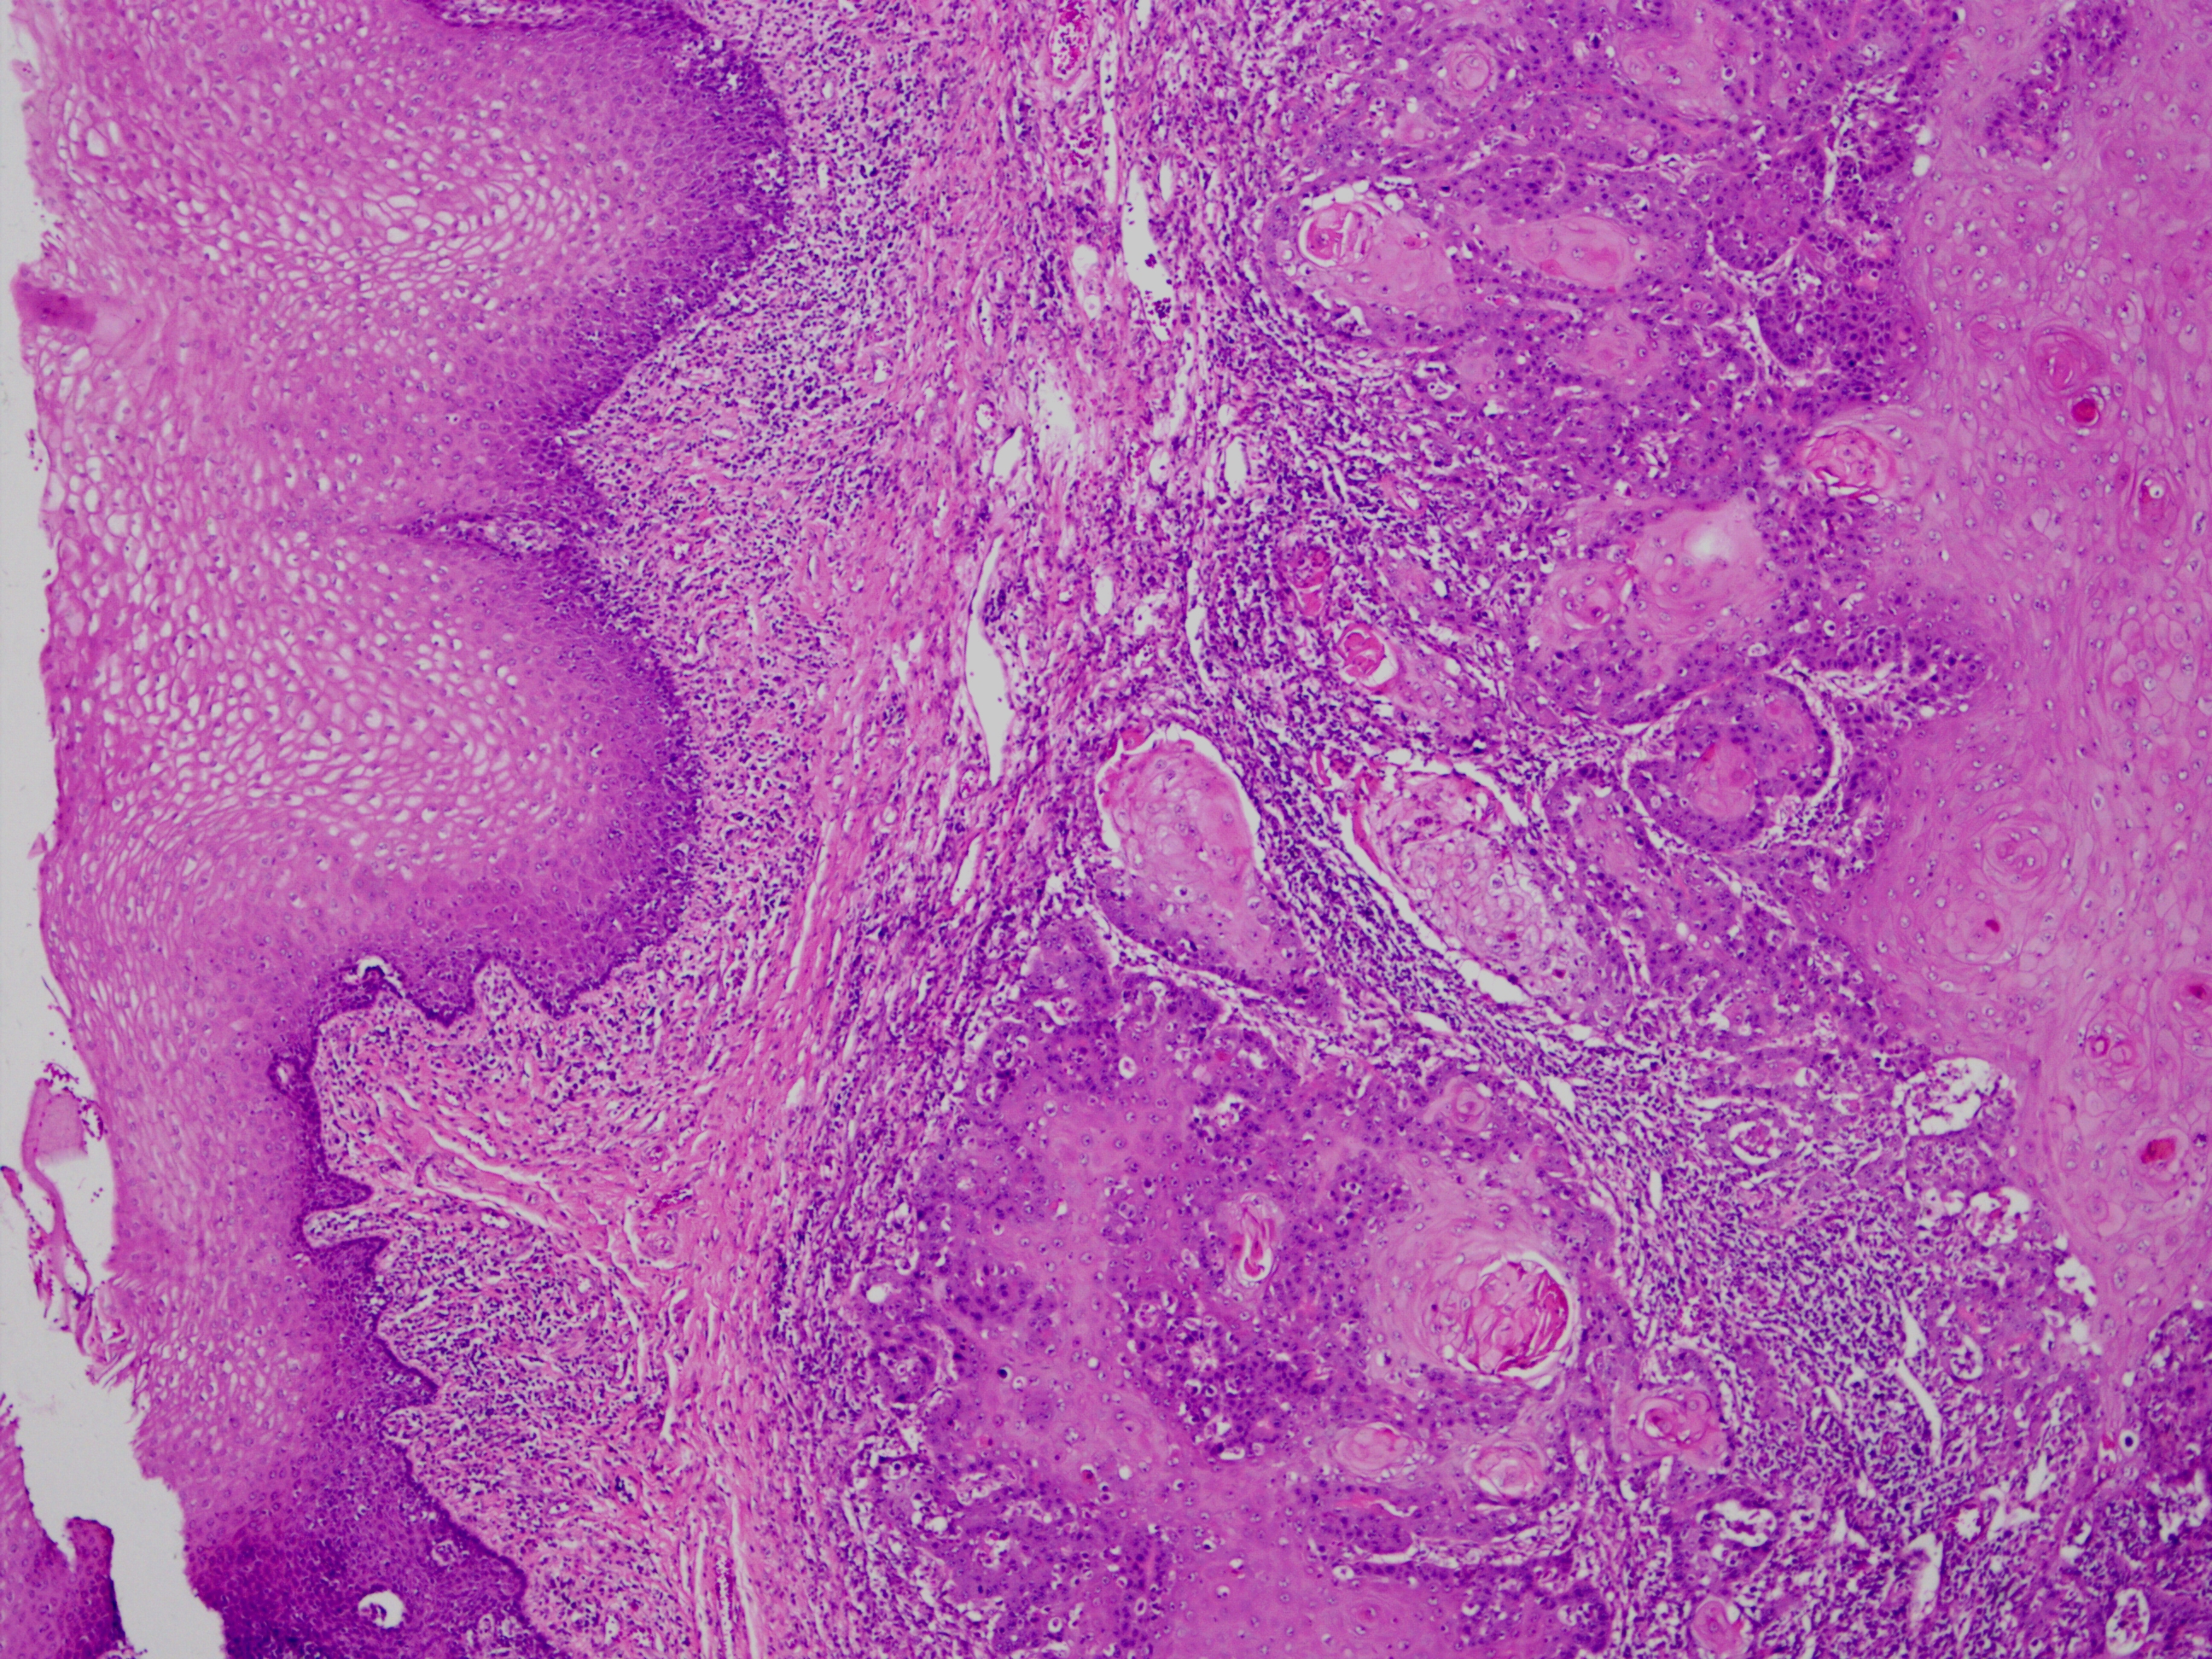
(H&E, ×40)
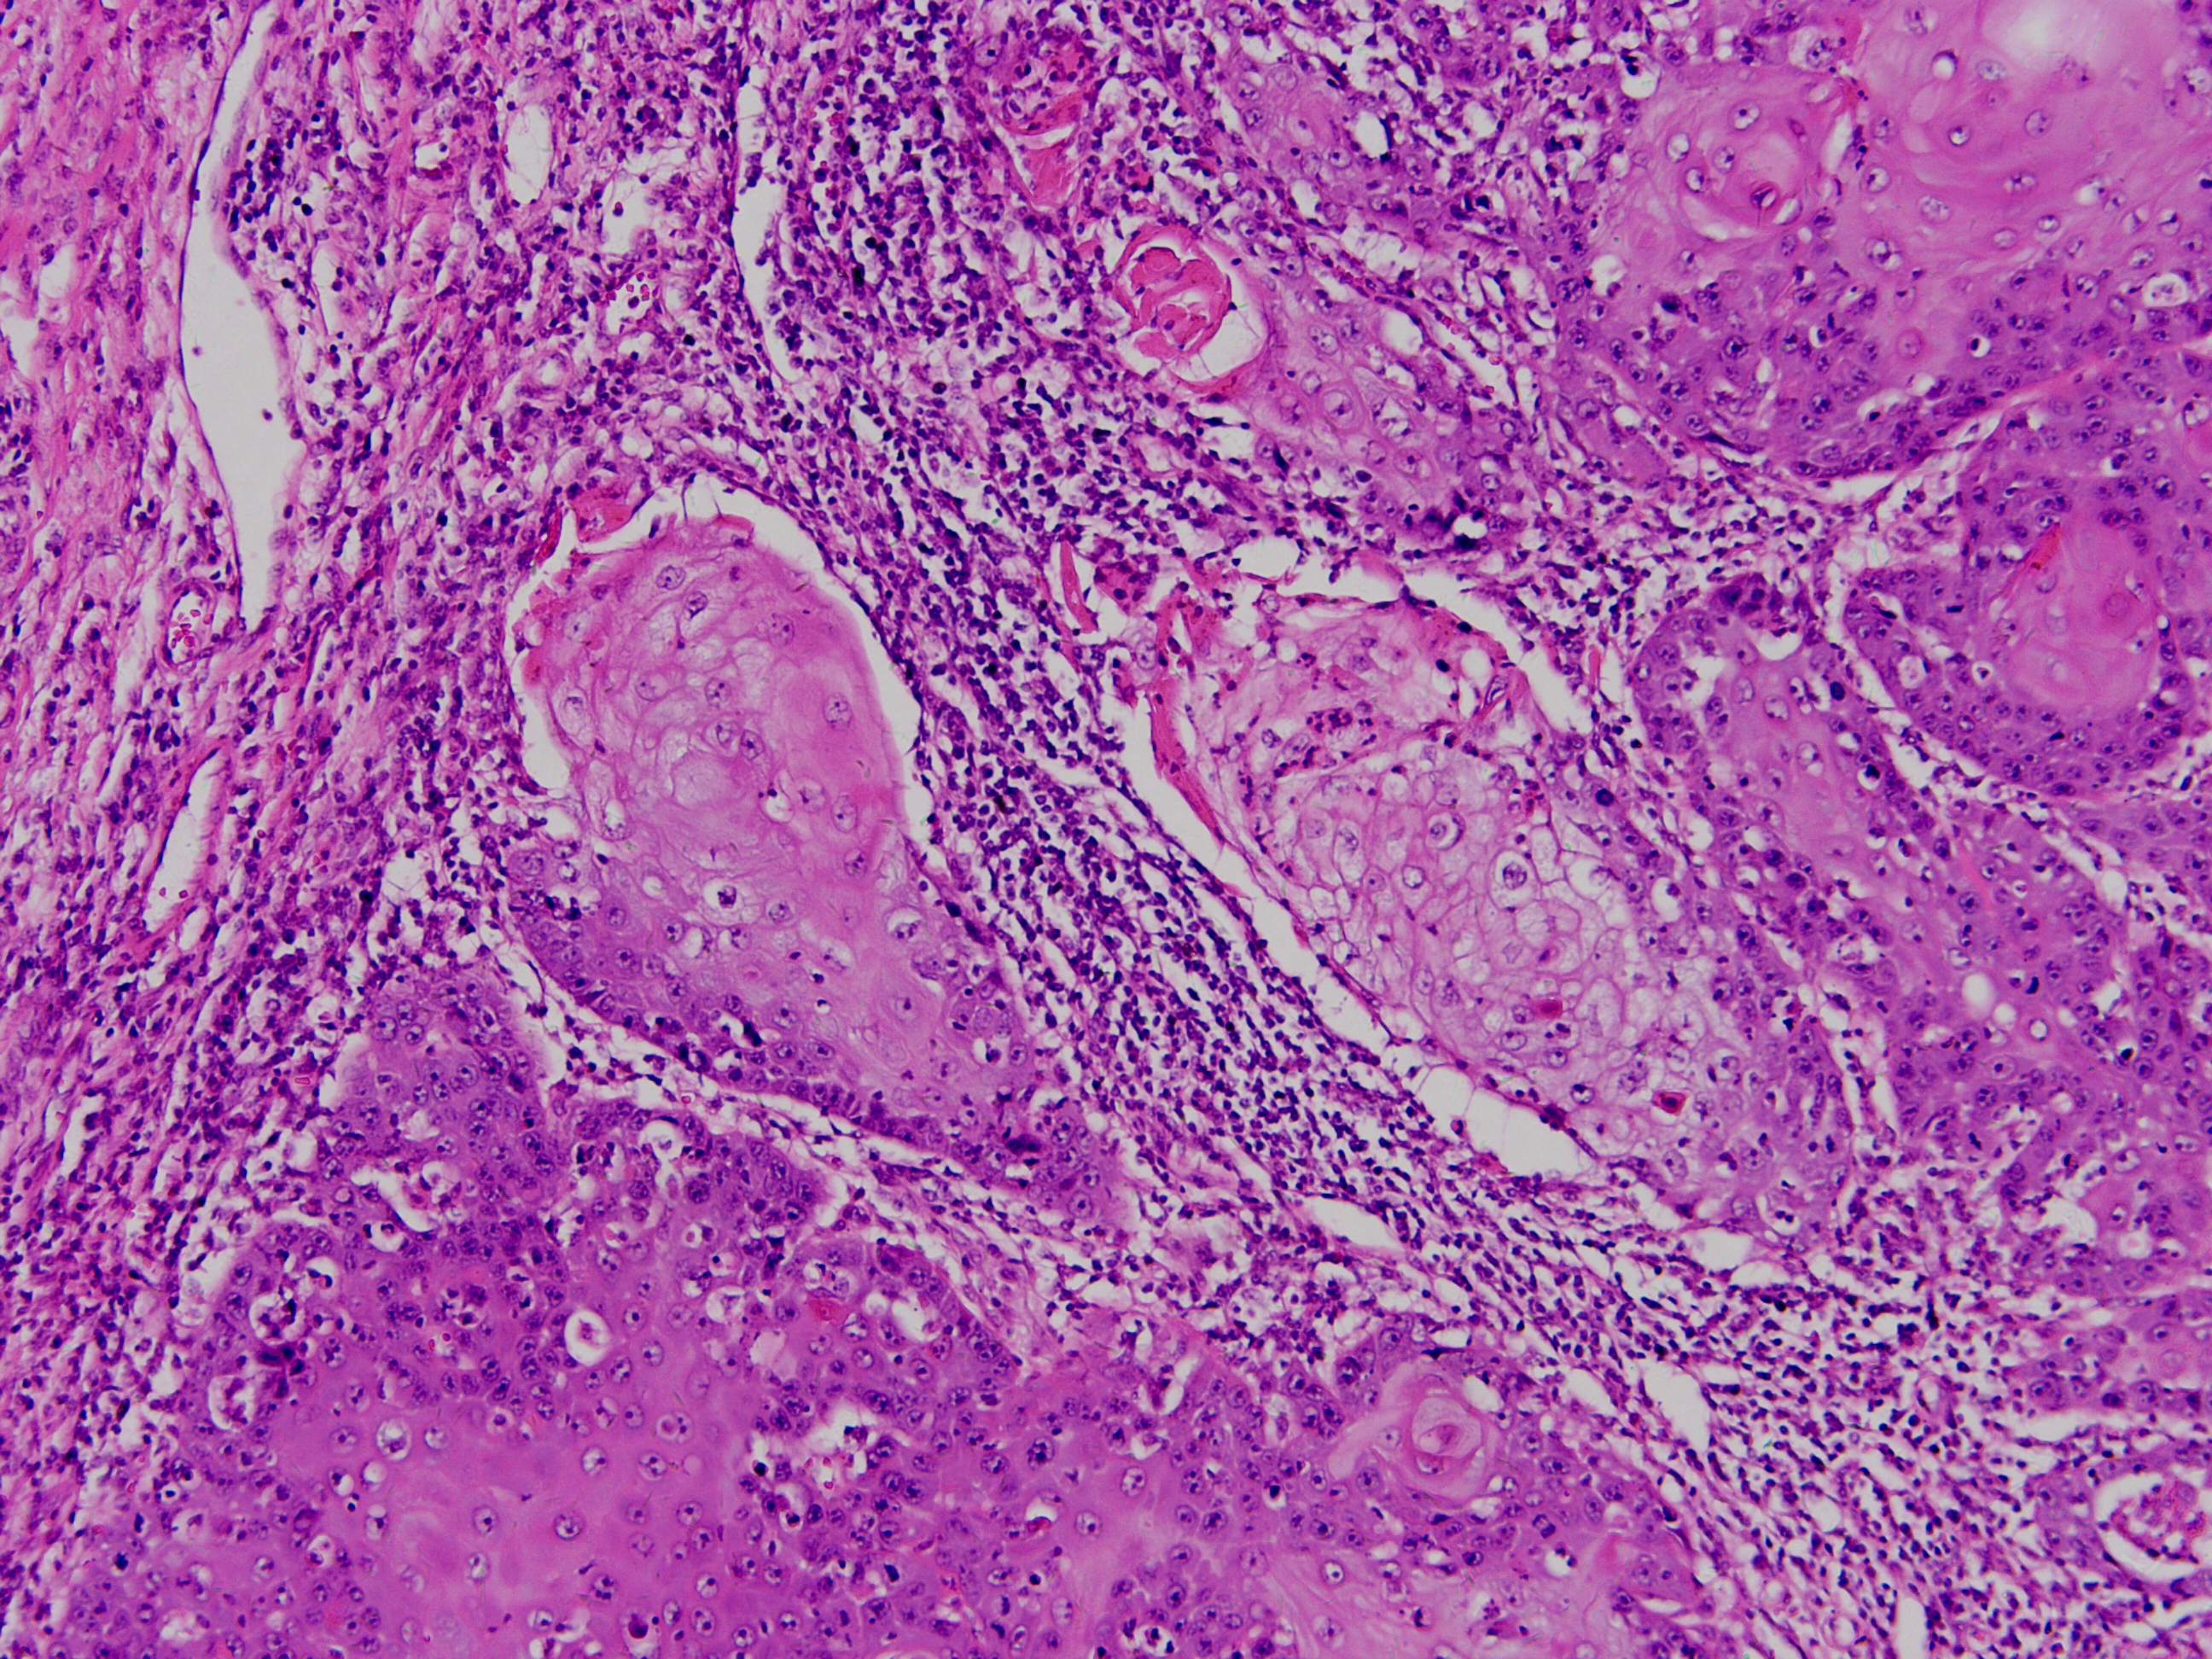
(H&E, ×100)
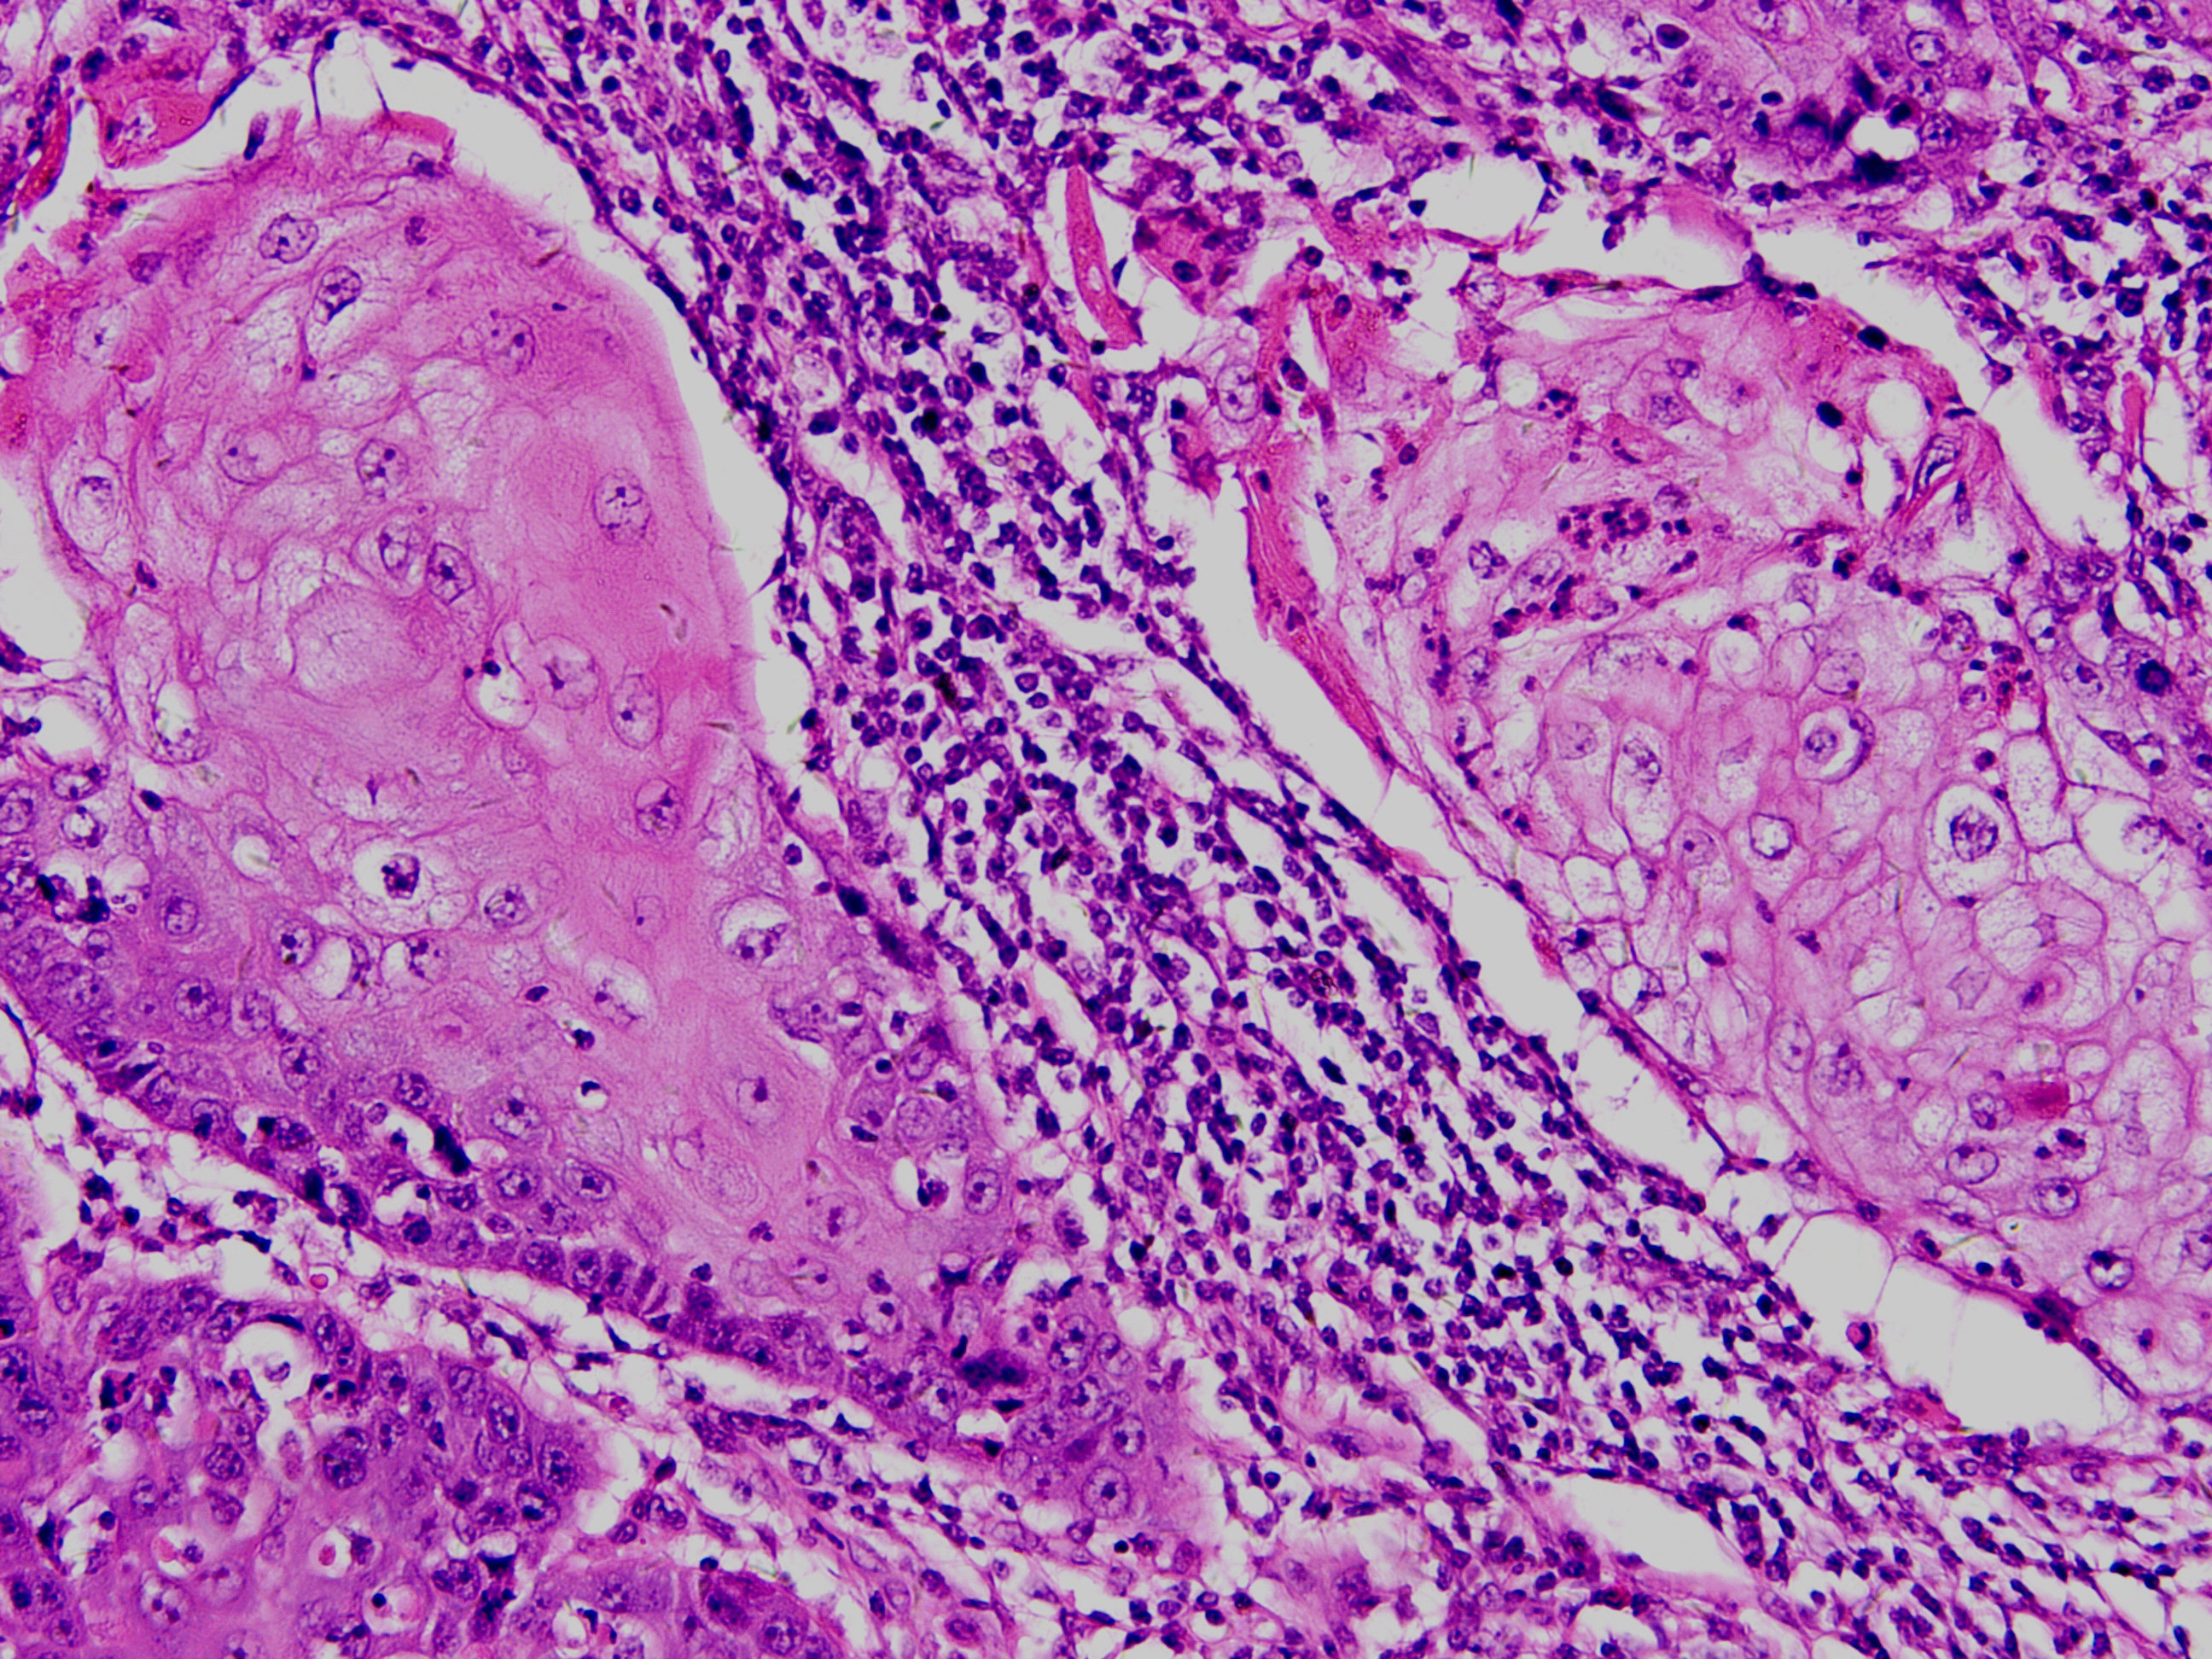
(H&E, ×200)
Hematoxylin and eosin section from the tongue, with the lesion photographed through the microscope.
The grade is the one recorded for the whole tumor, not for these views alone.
Pathology gave a diagnosis of well differentiated squamous cell carcinoma of the tongue.